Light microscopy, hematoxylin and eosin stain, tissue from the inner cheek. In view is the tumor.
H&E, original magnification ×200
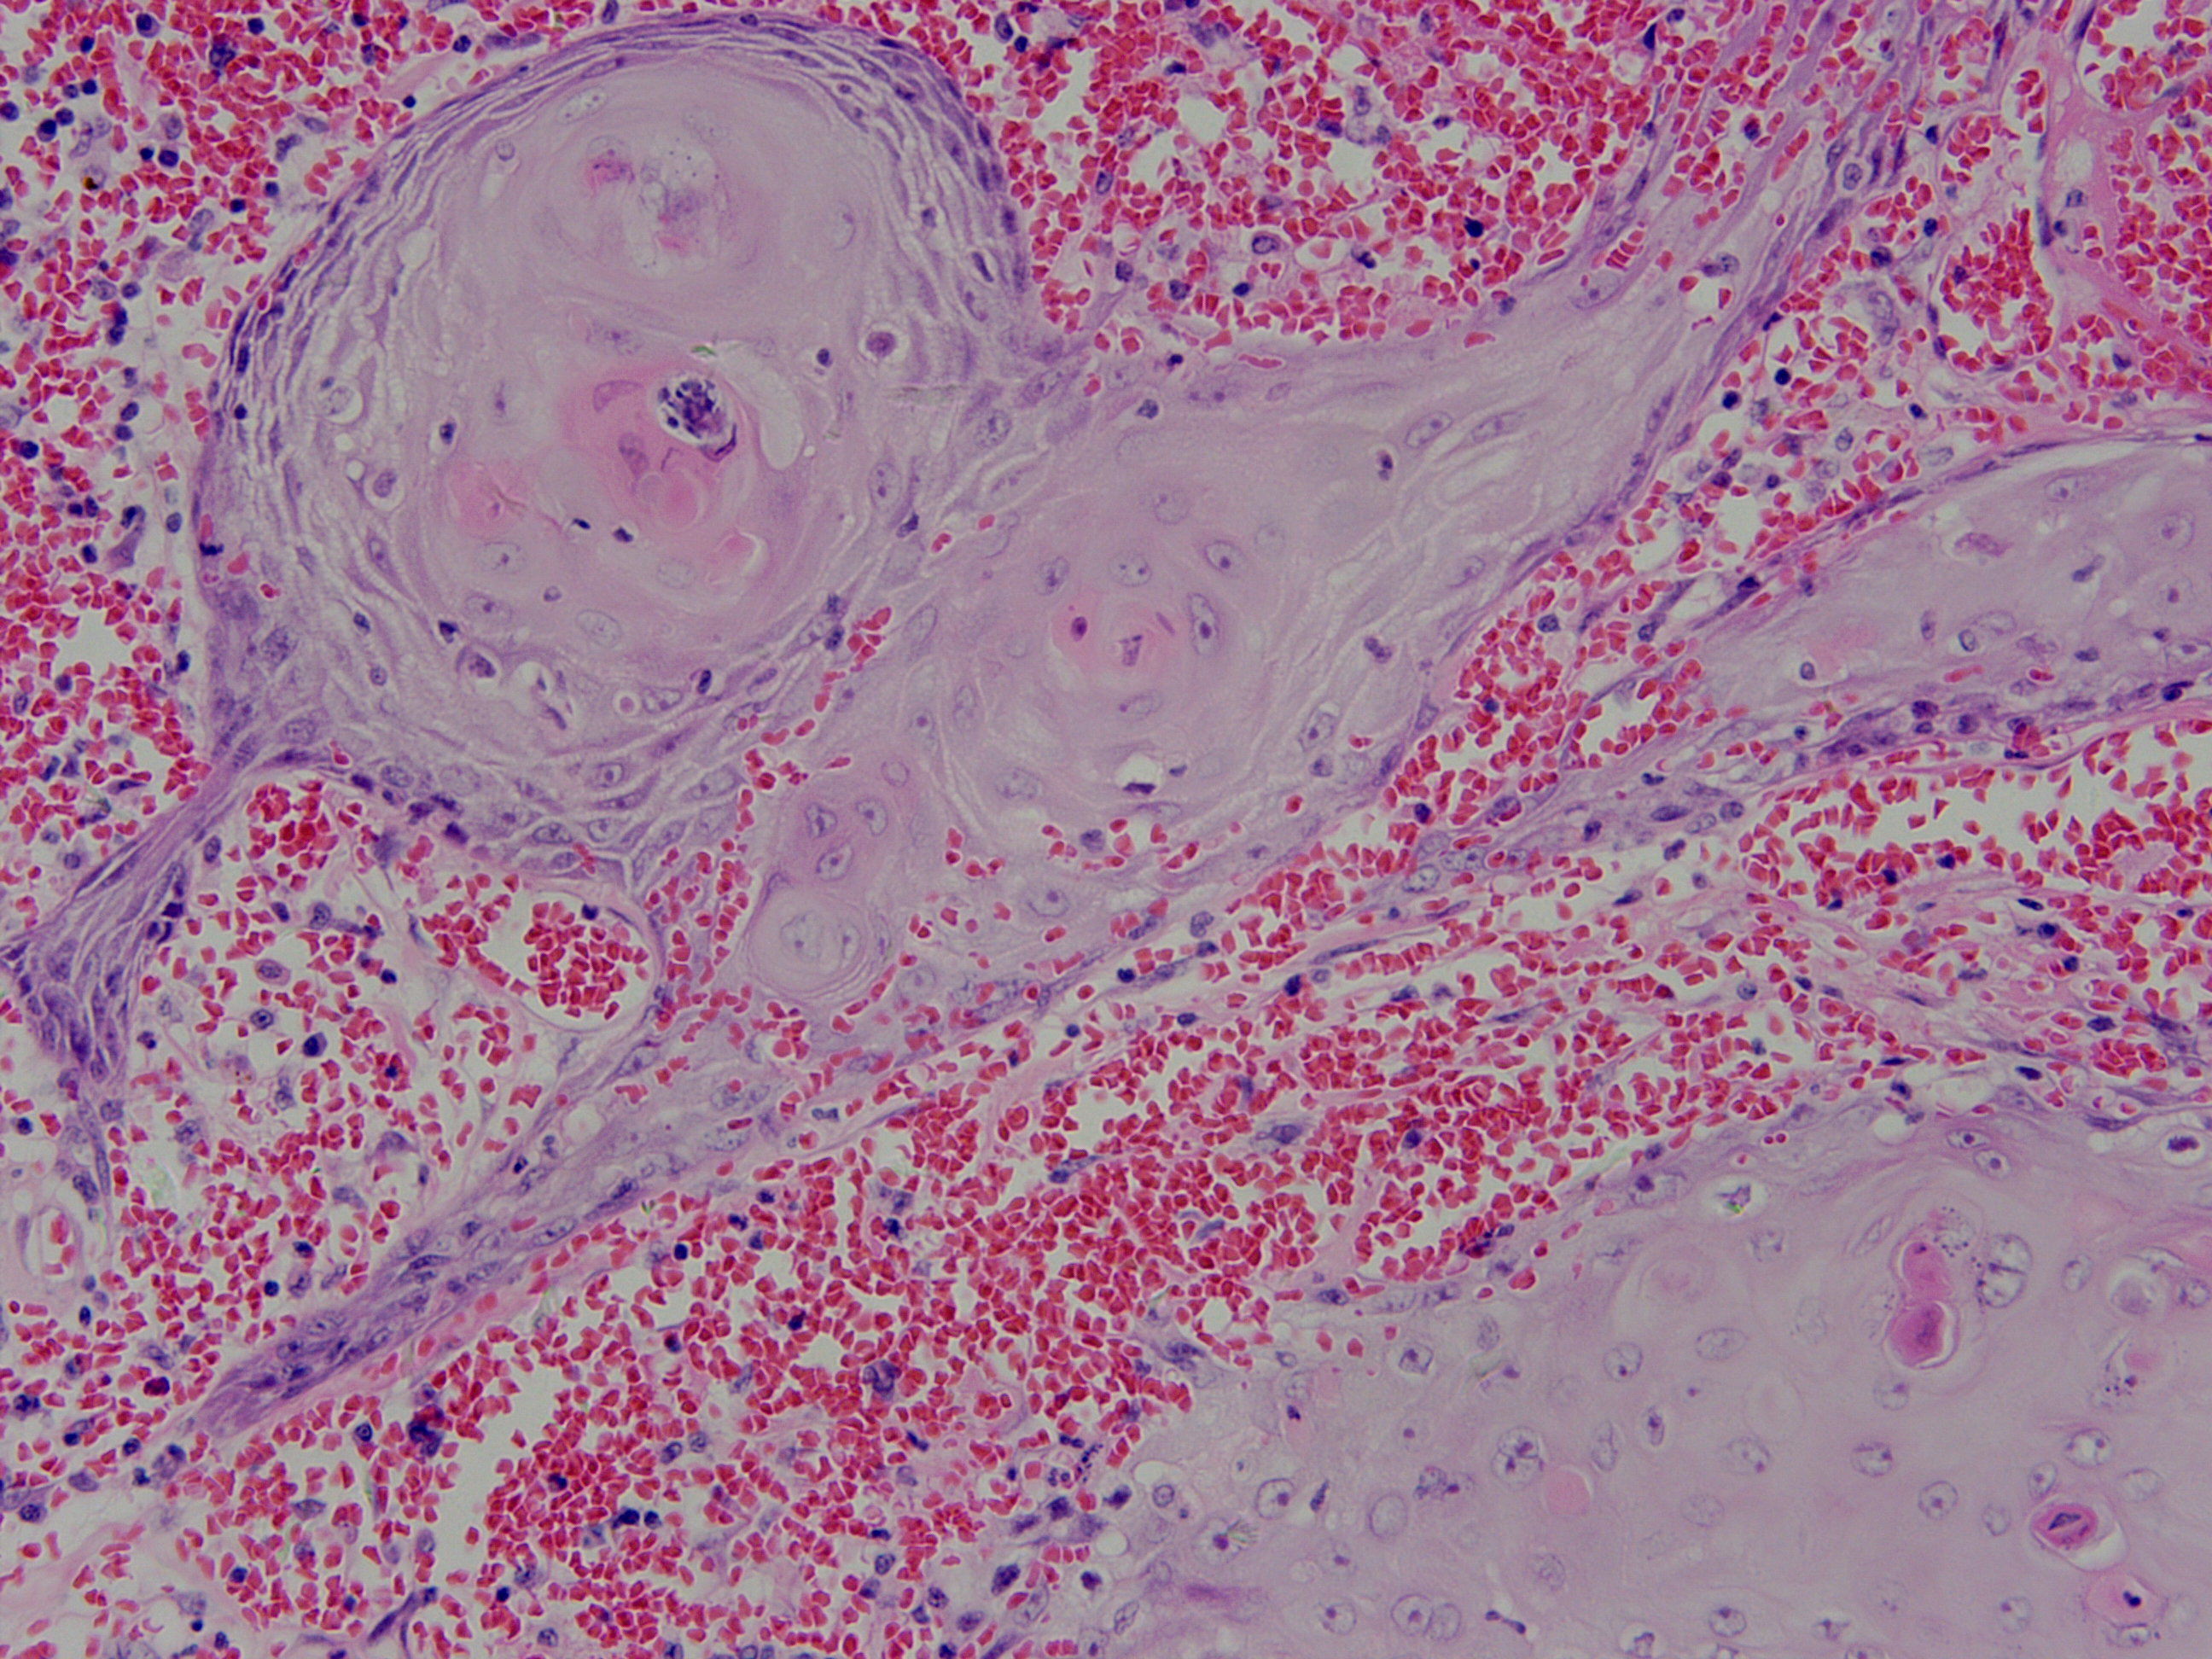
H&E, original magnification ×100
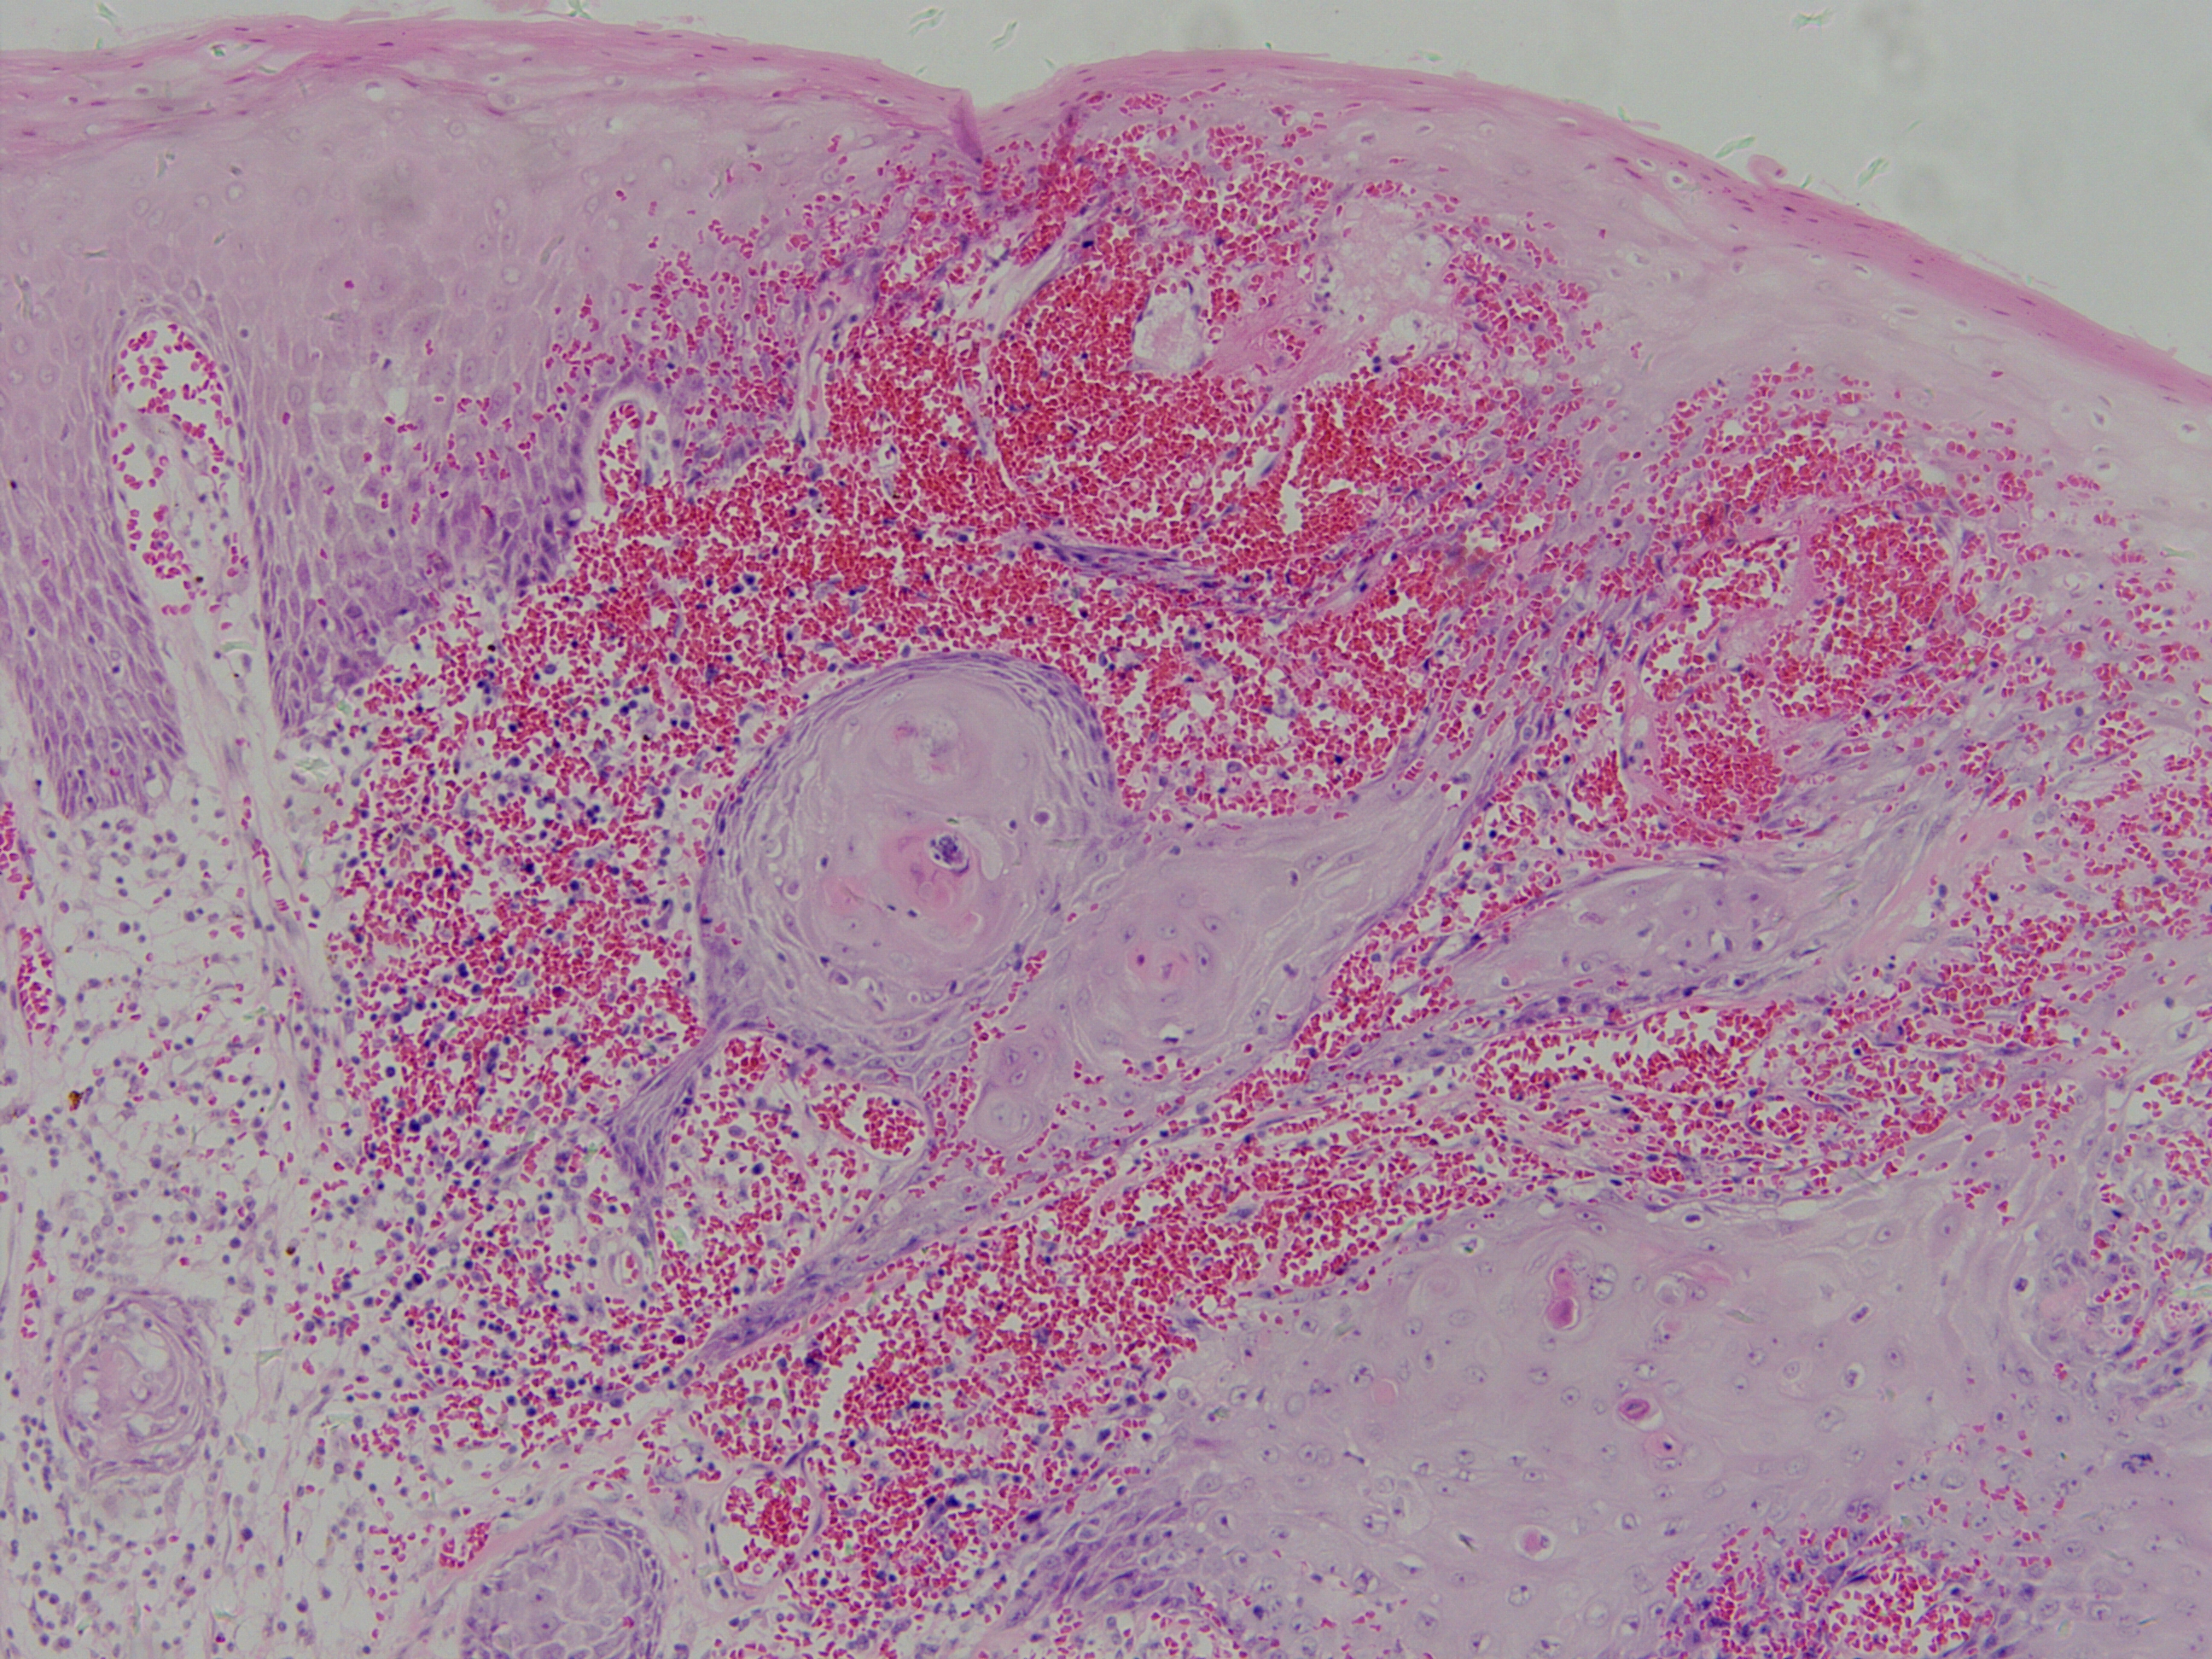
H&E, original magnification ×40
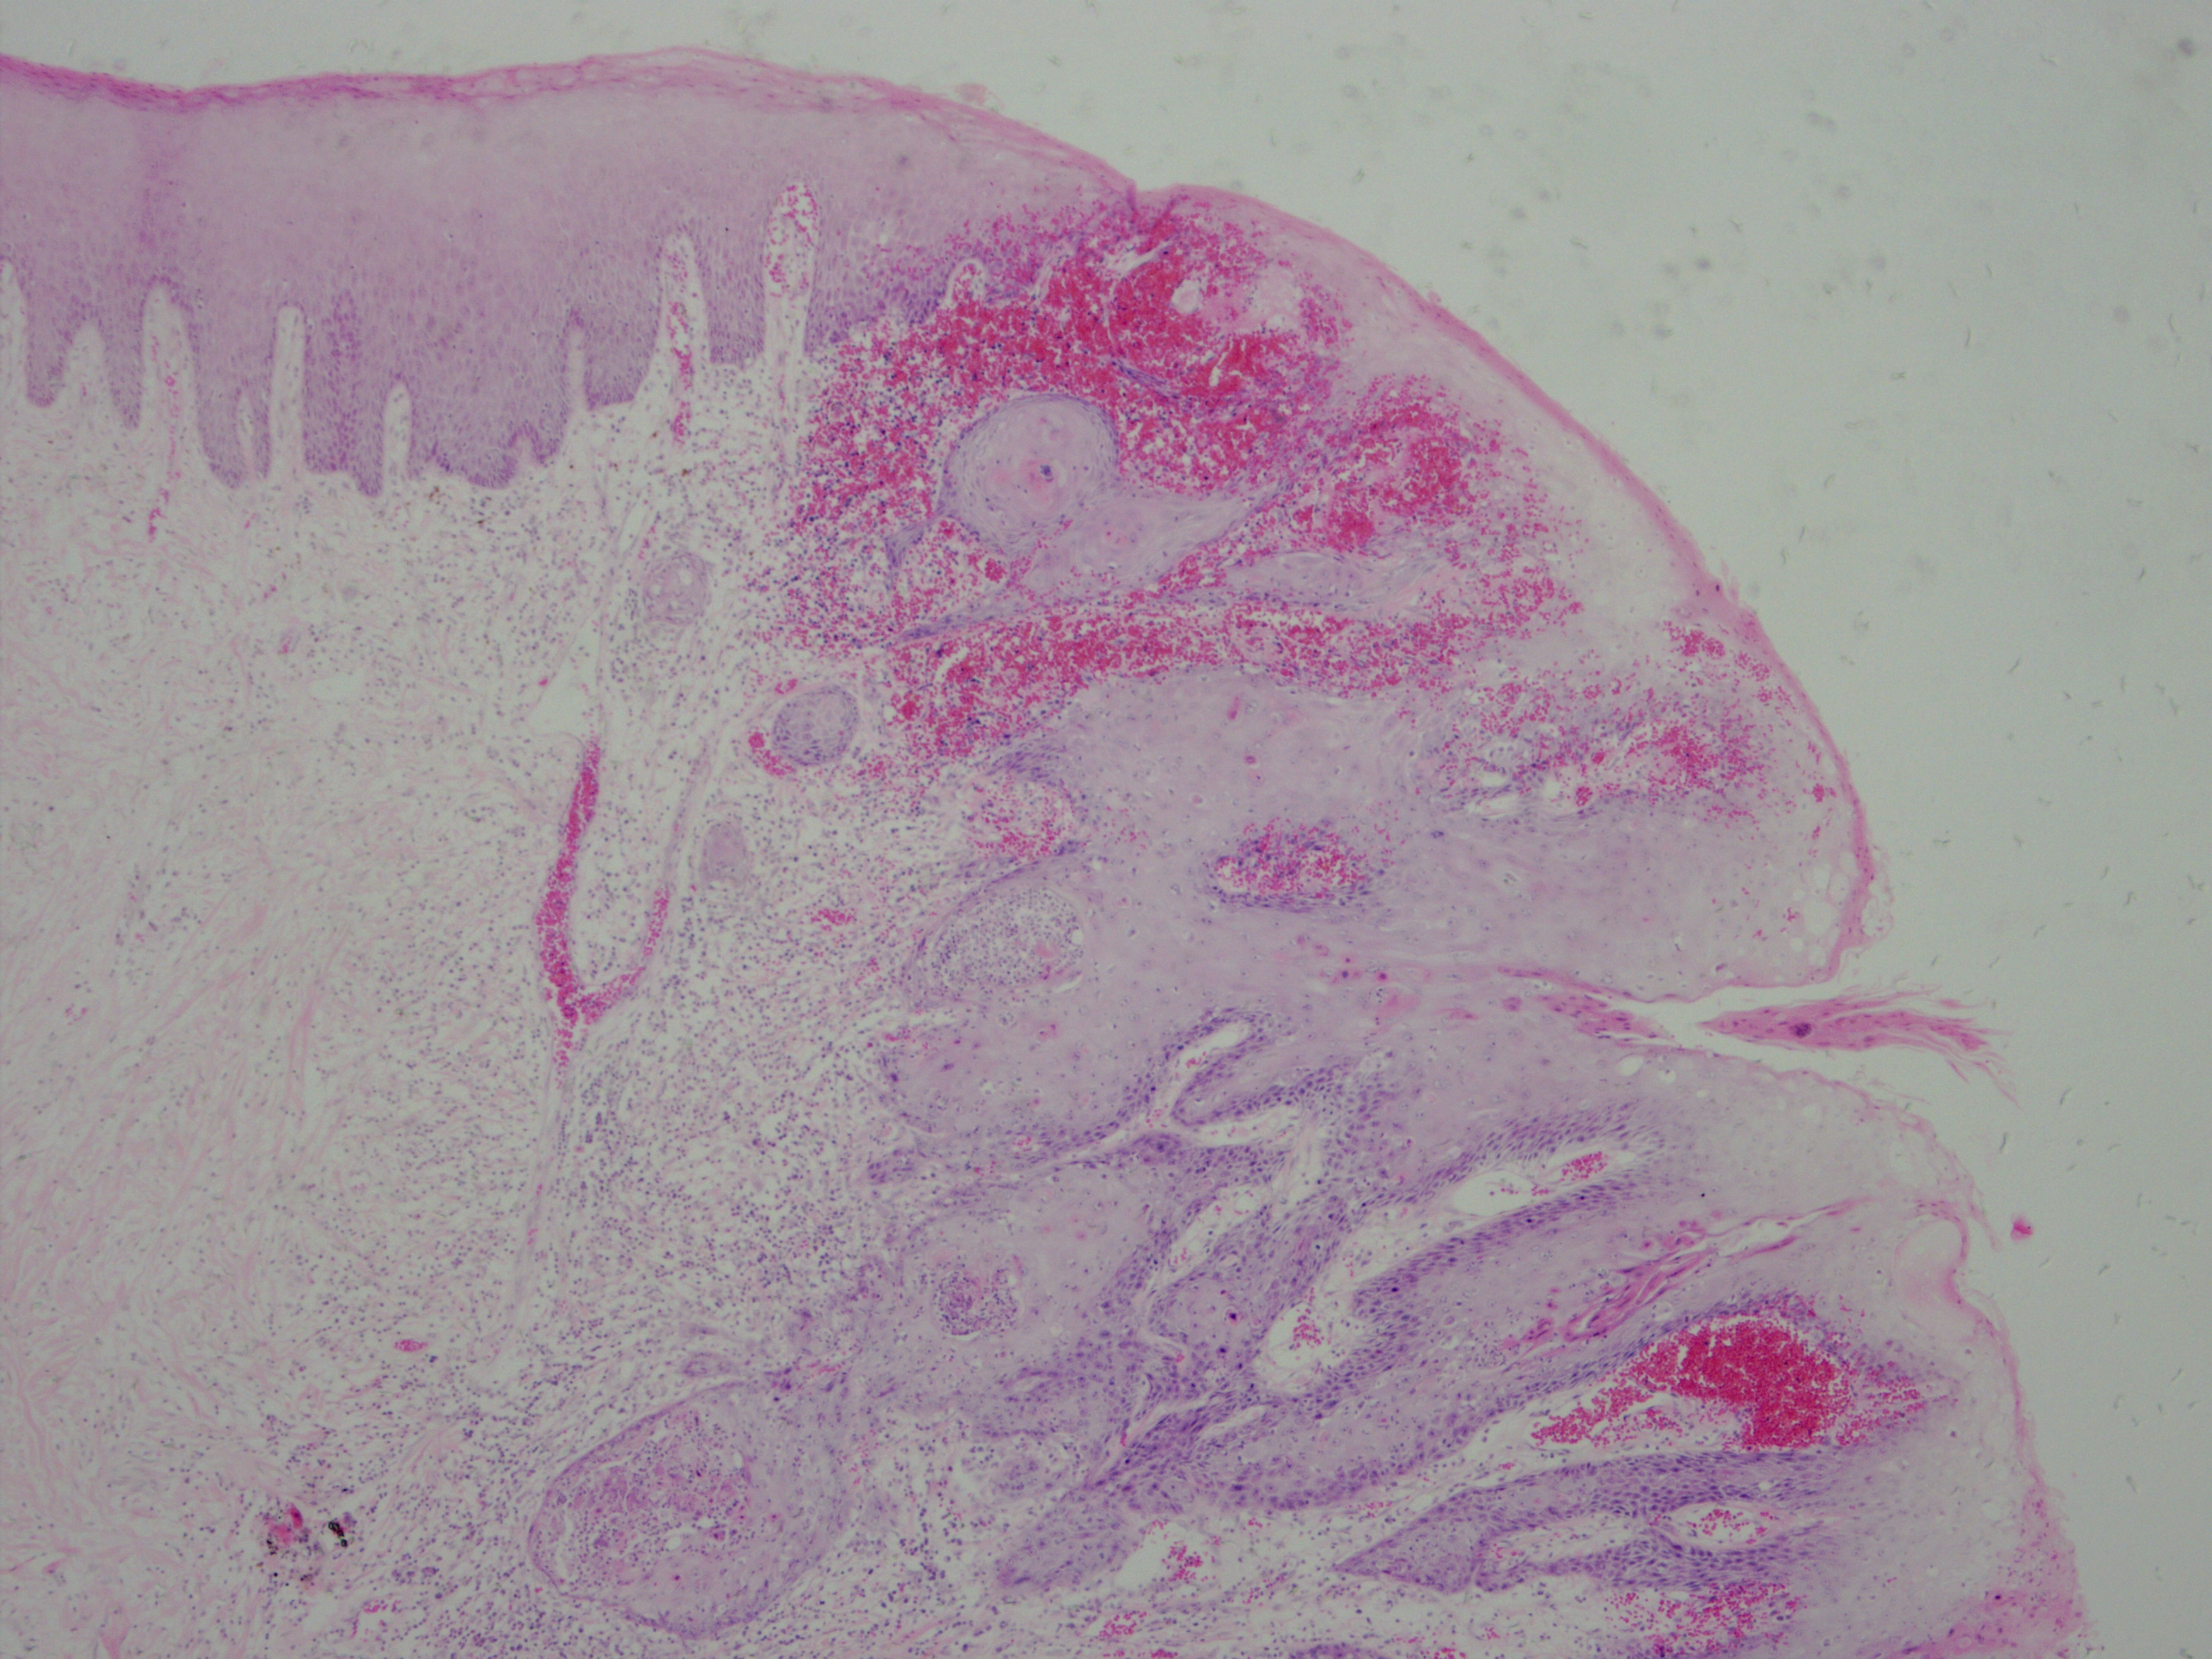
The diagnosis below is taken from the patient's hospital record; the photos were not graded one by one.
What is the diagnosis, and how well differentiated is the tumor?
Squamous cell carcinoma (SCC), well differentiated.